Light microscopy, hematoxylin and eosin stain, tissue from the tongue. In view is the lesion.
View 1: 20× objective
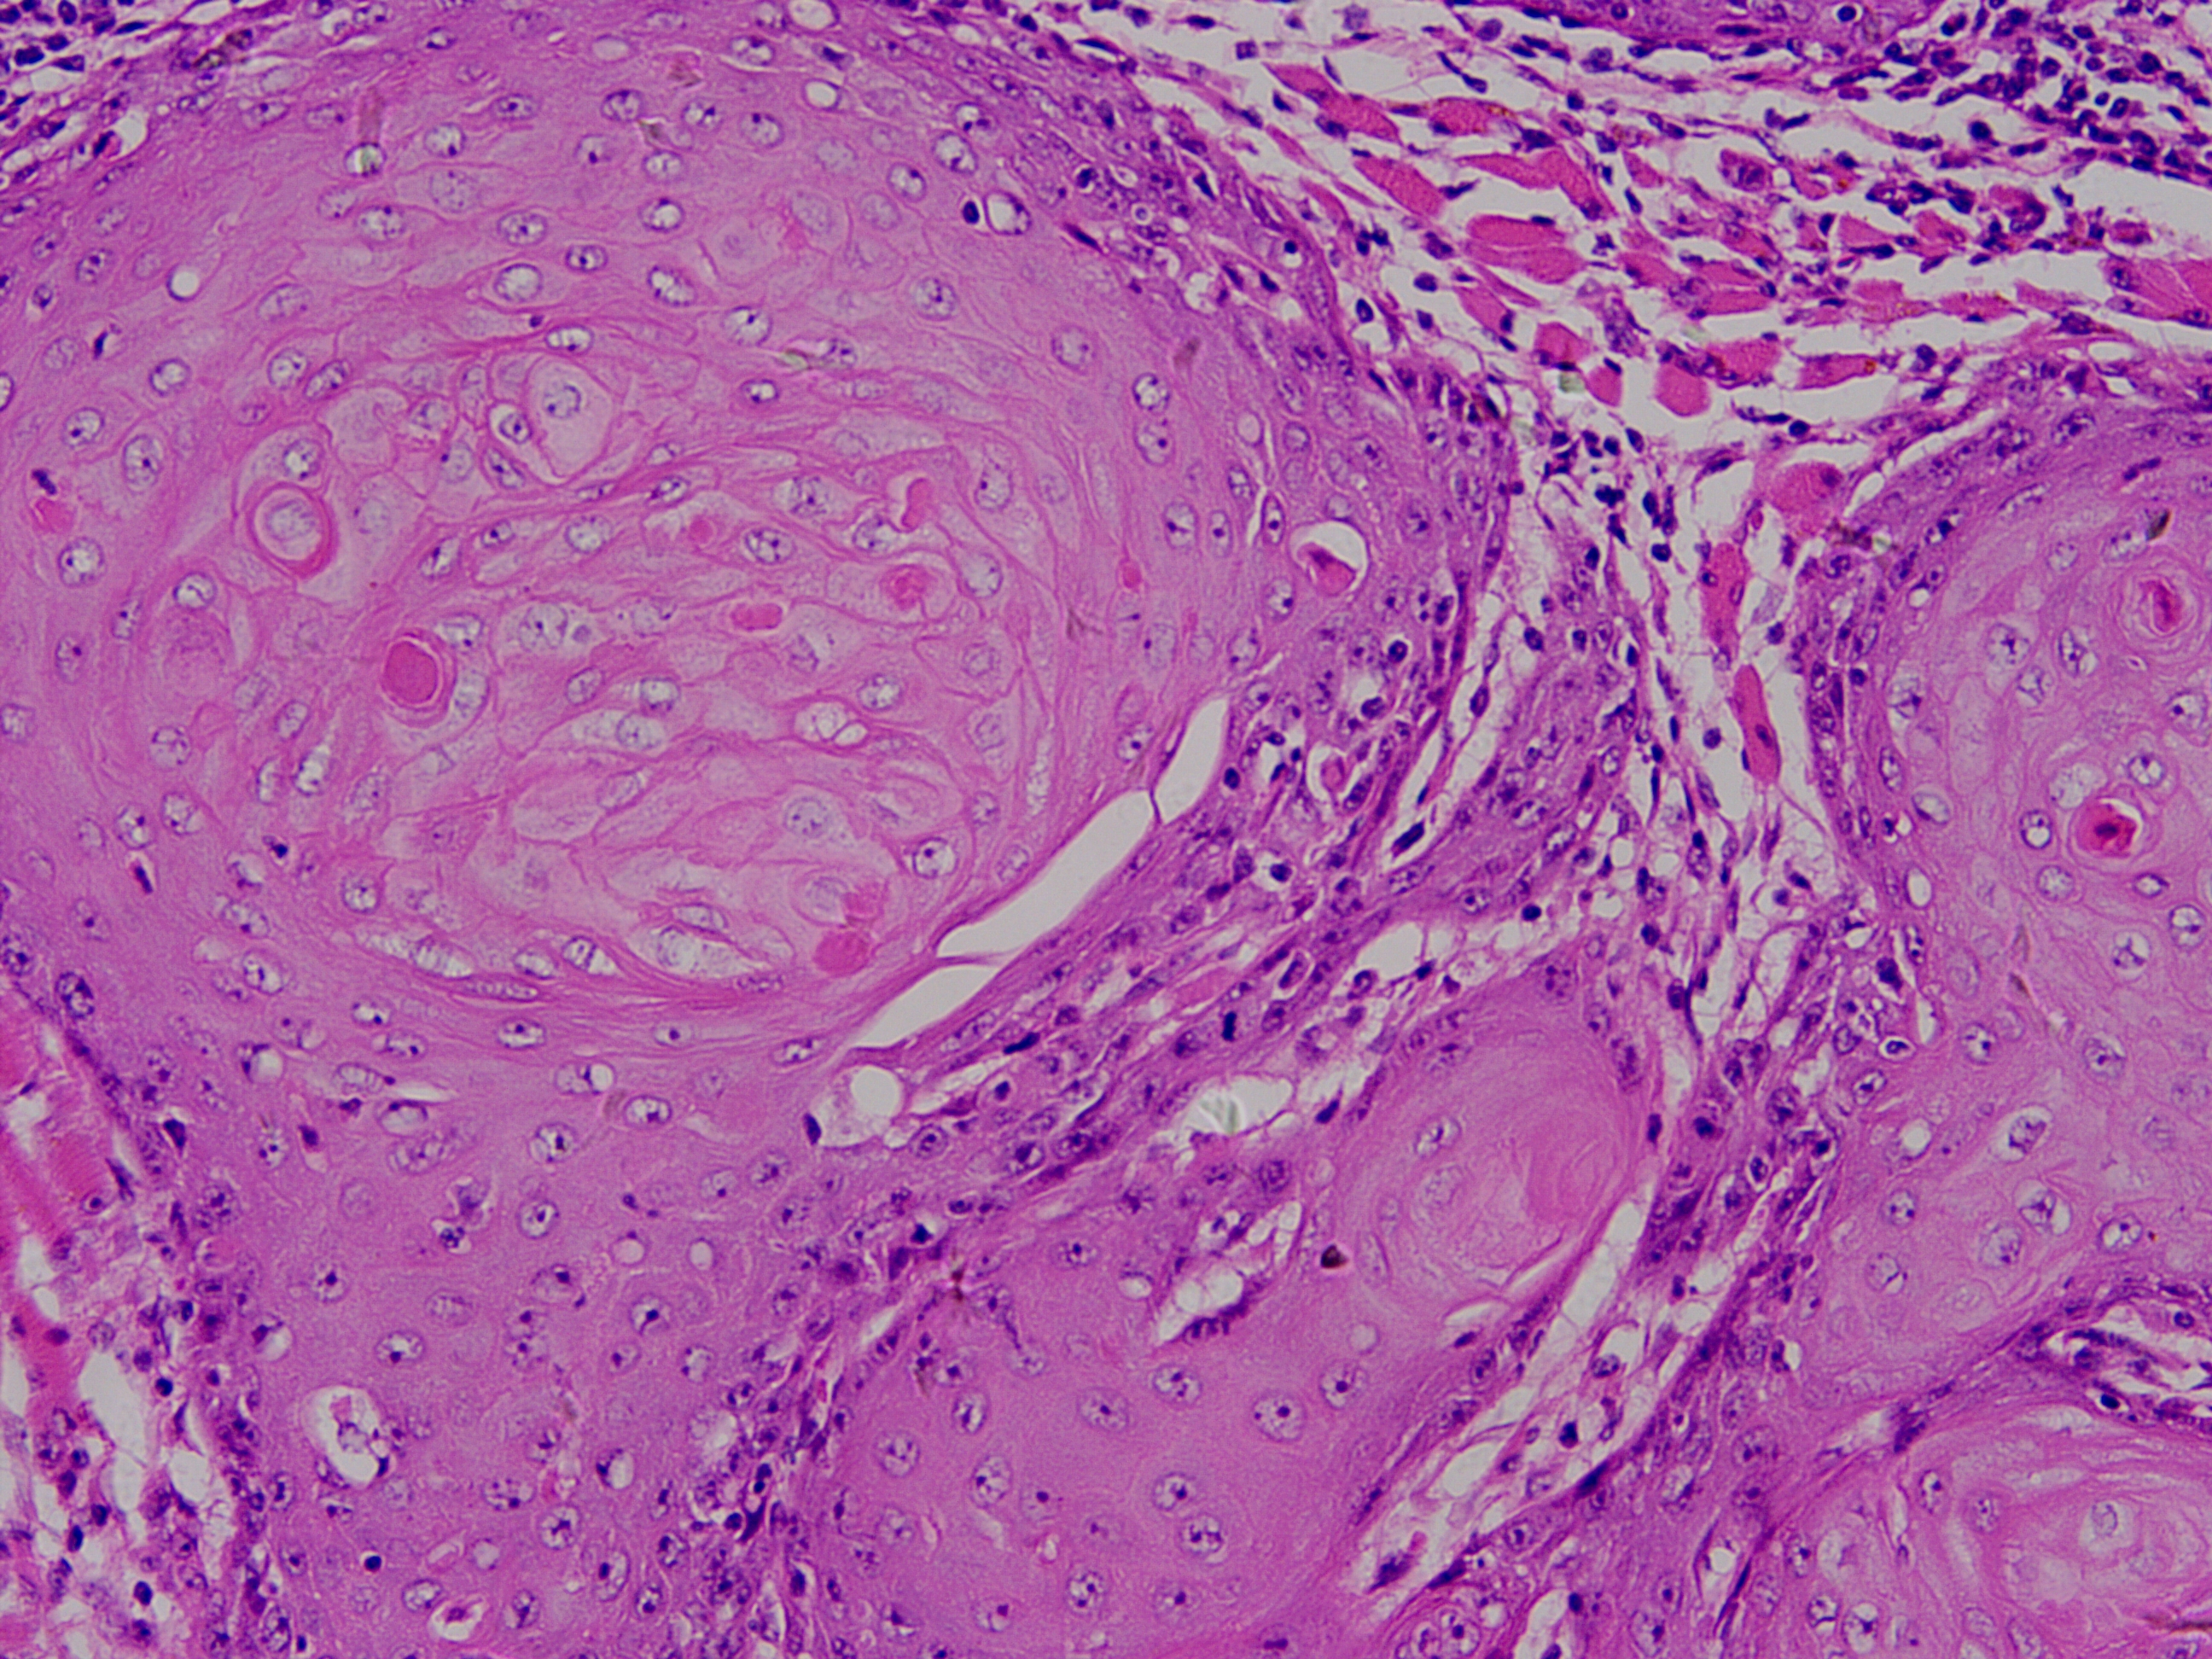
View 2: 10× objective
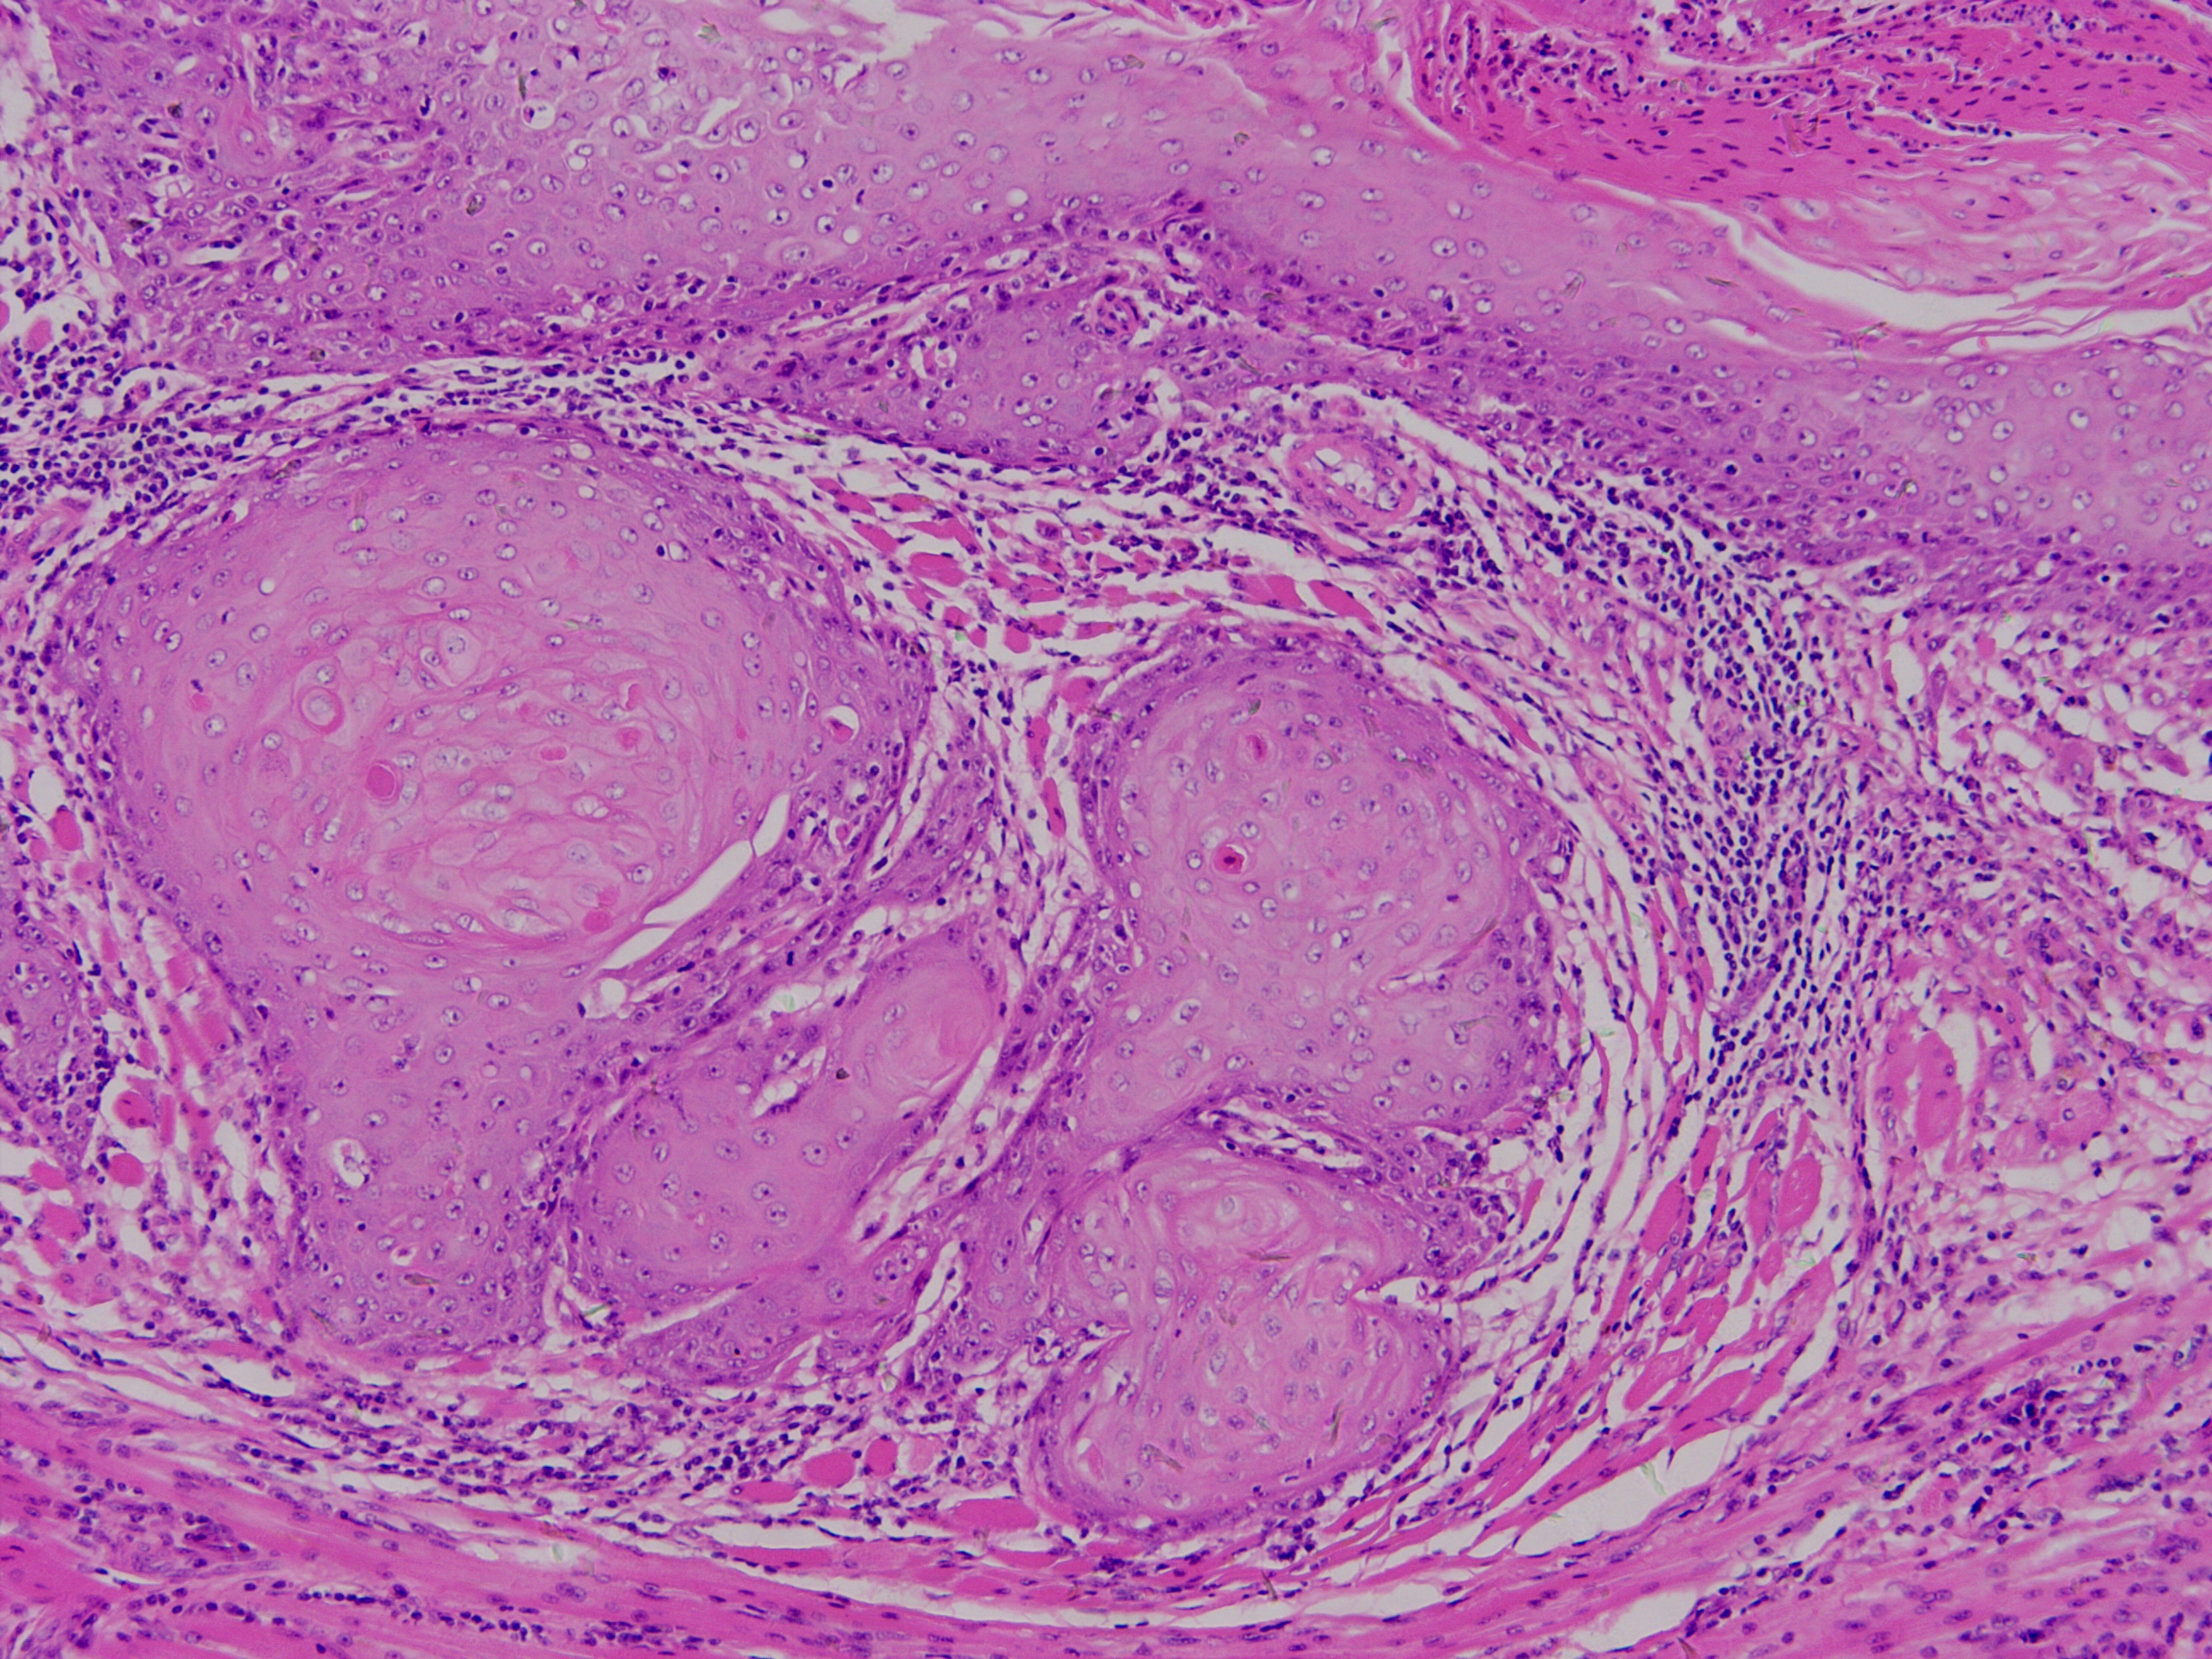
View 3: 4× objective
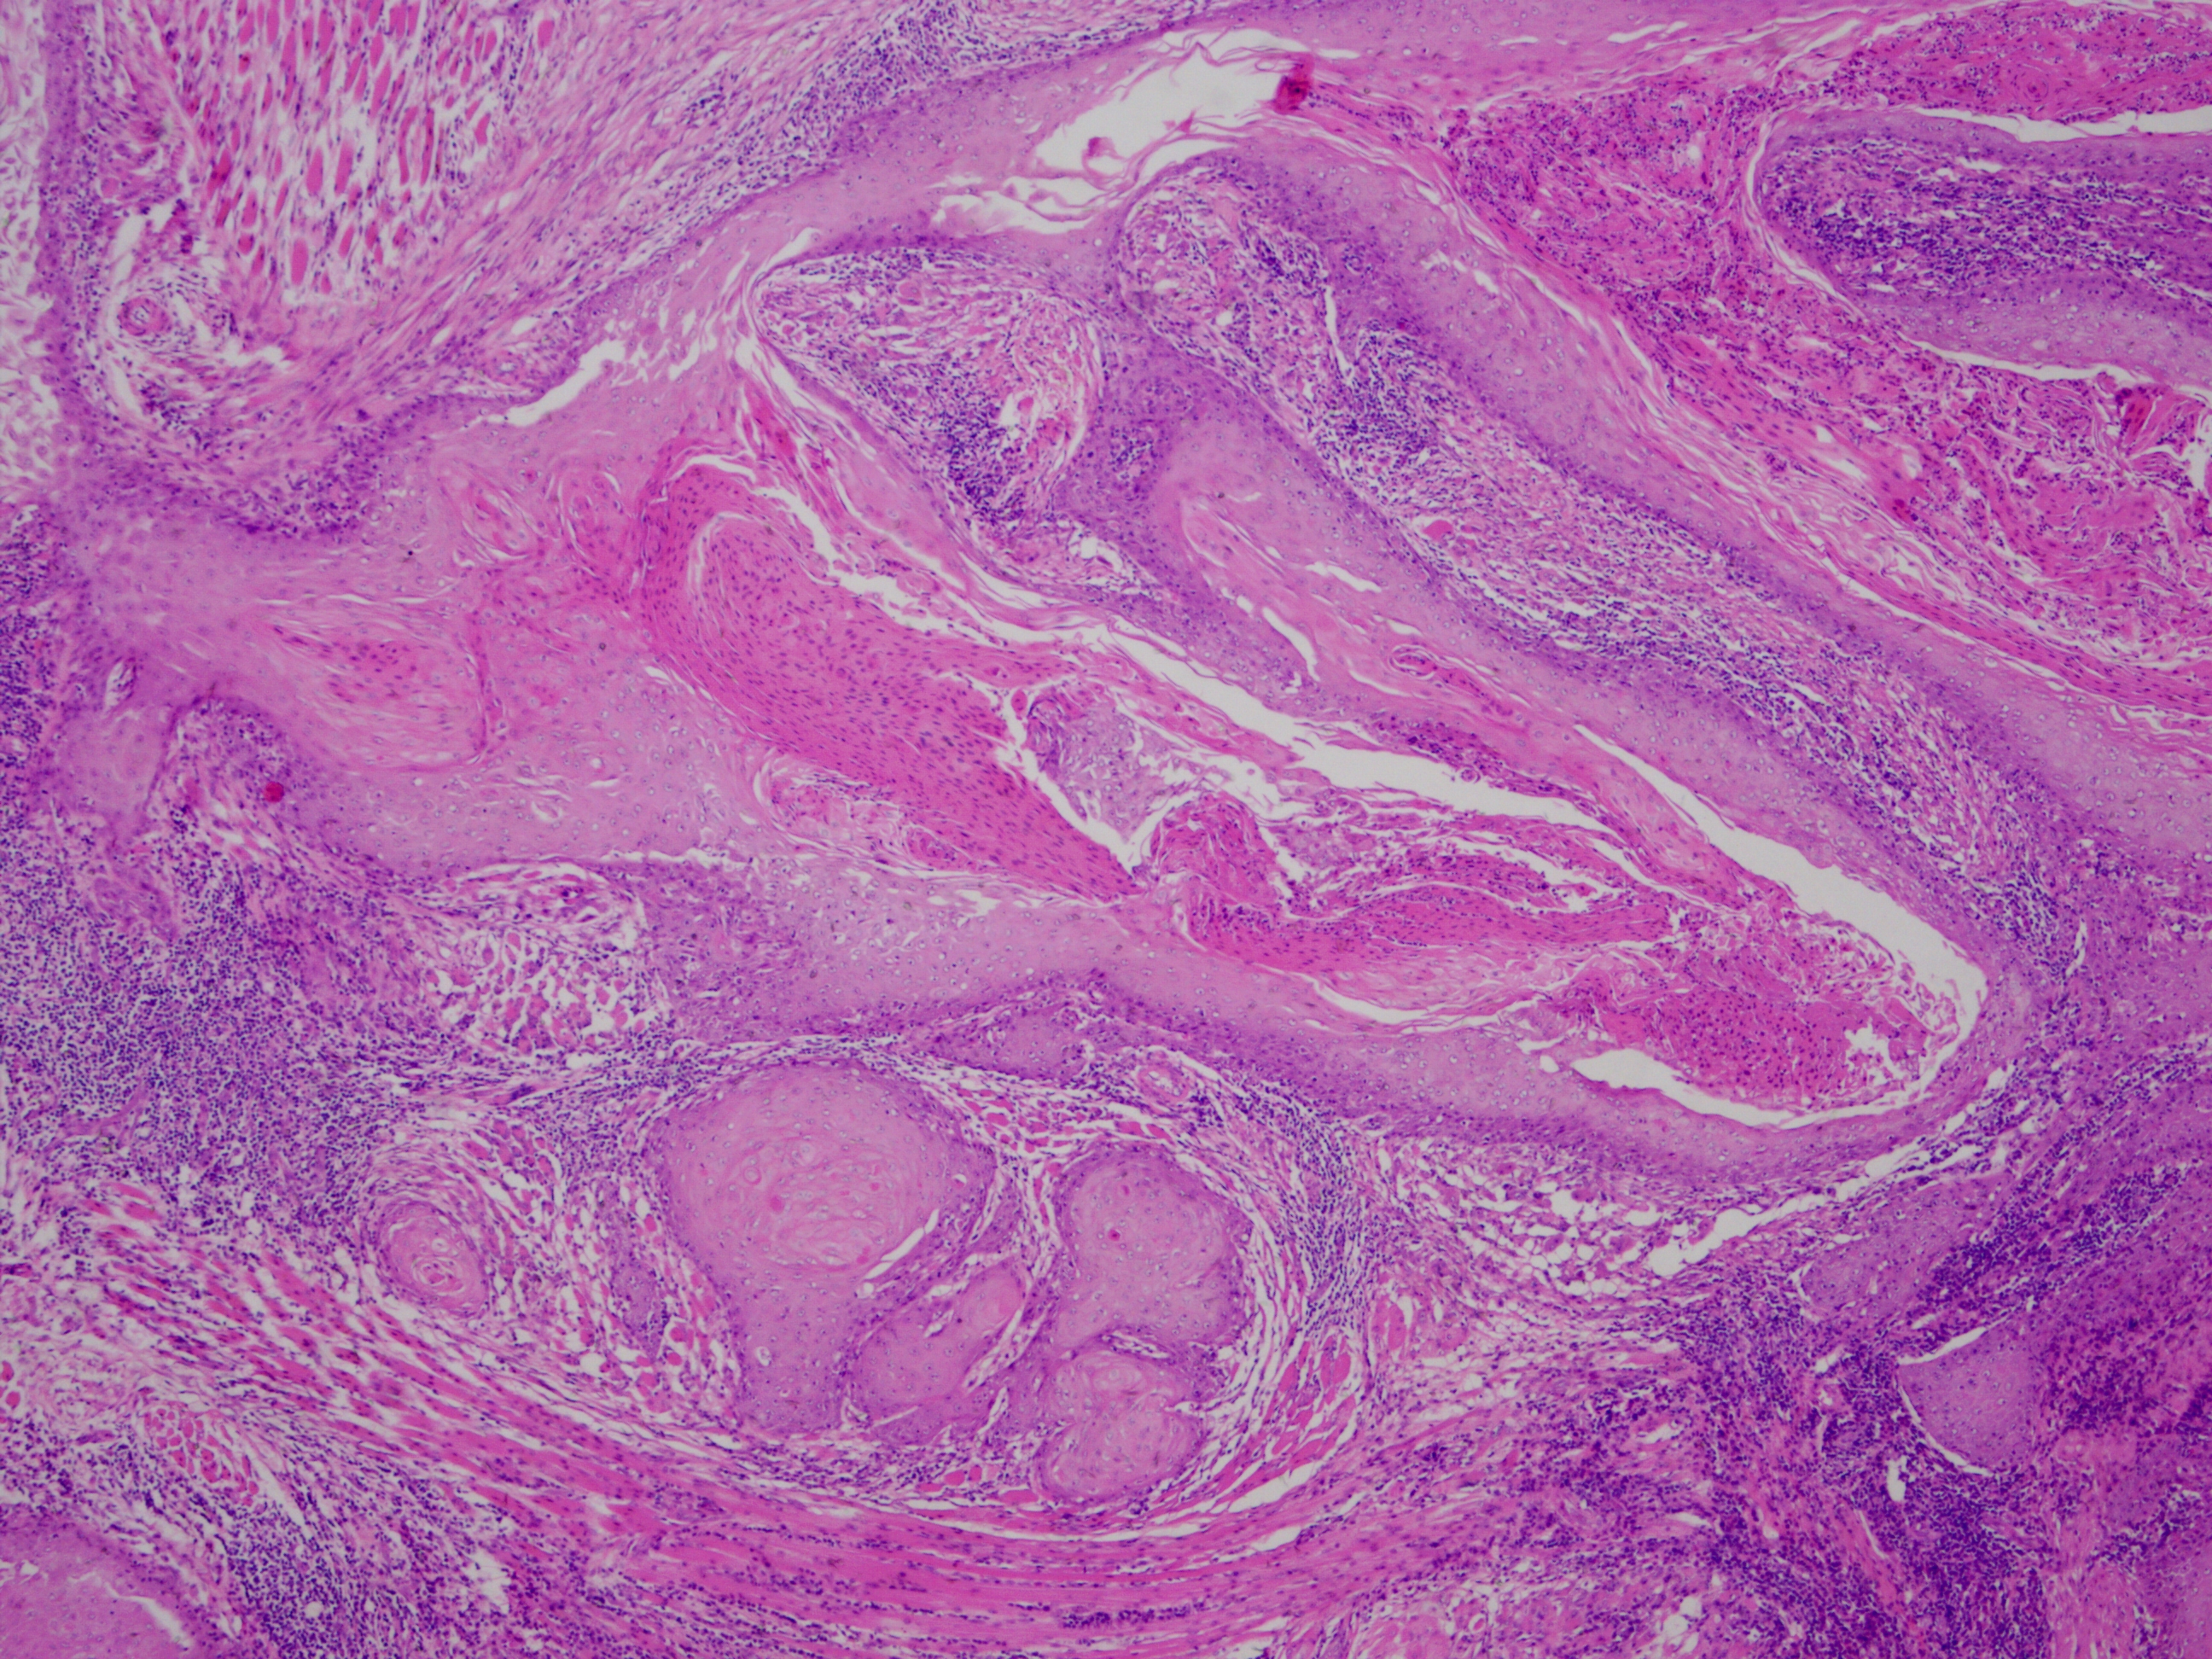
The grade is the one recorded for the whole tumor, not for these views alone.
{"diagnosis": "oral squamous cell carcinoma", "differentiation": "well differentiated"}